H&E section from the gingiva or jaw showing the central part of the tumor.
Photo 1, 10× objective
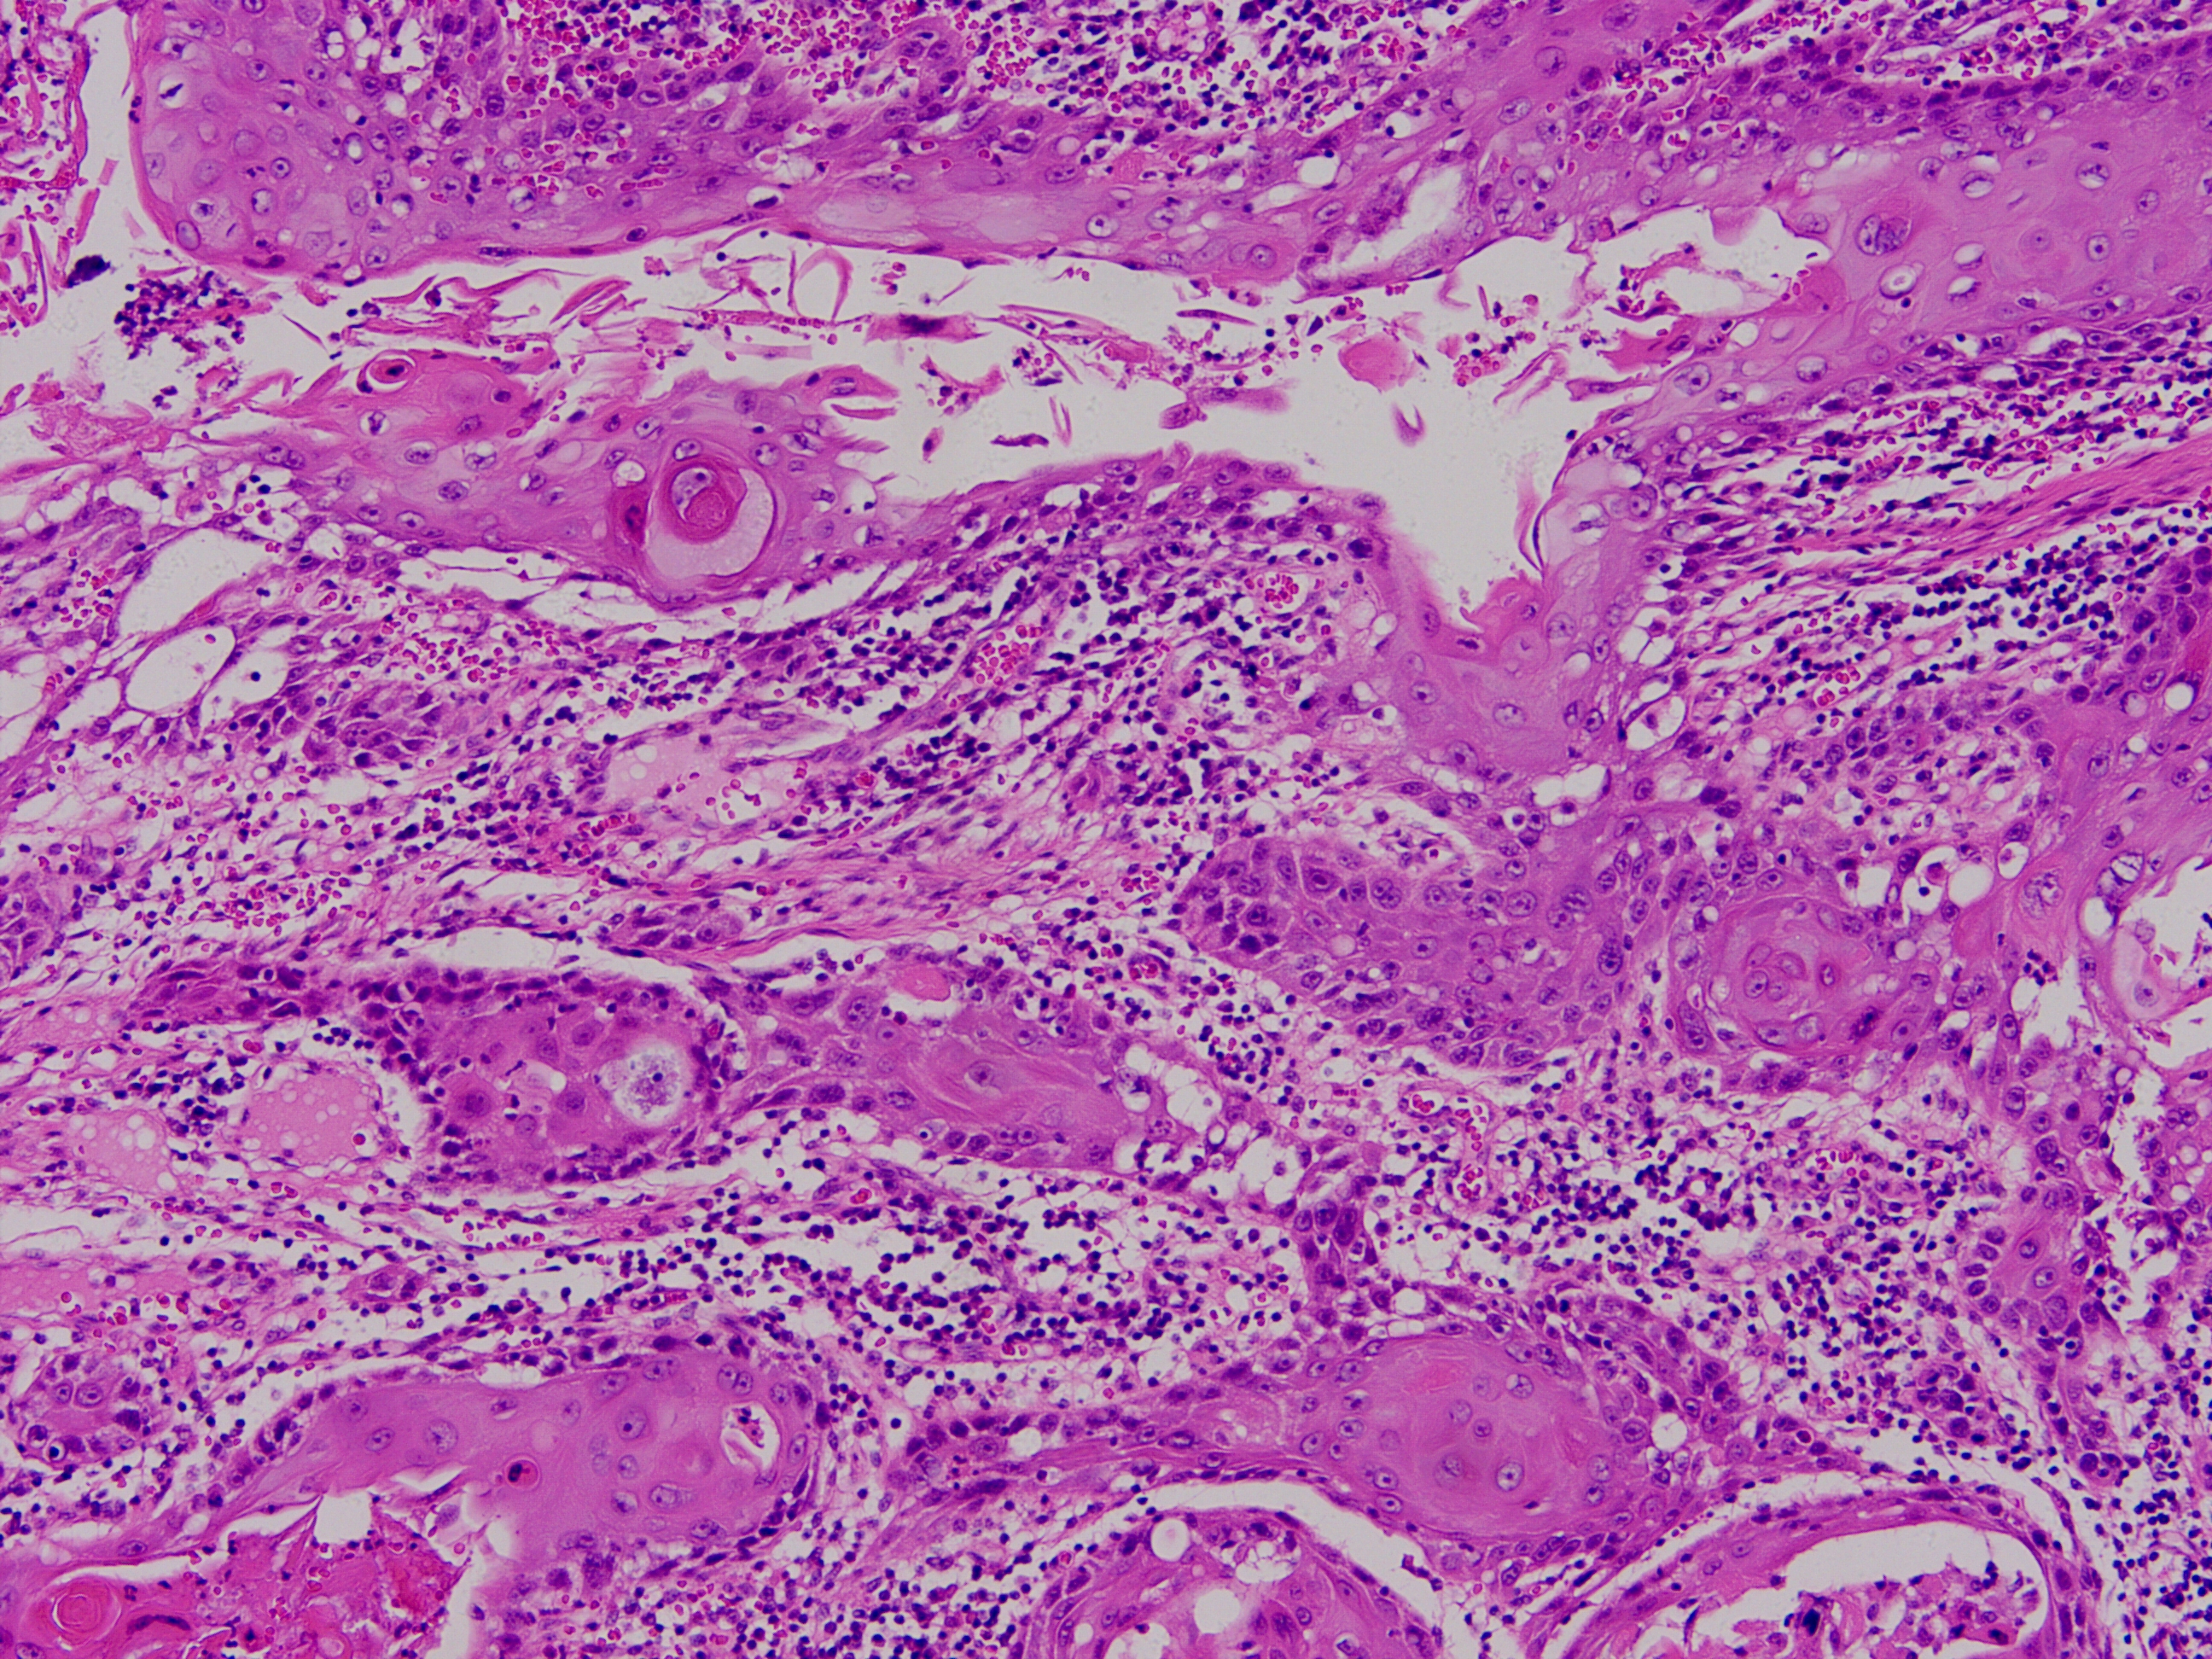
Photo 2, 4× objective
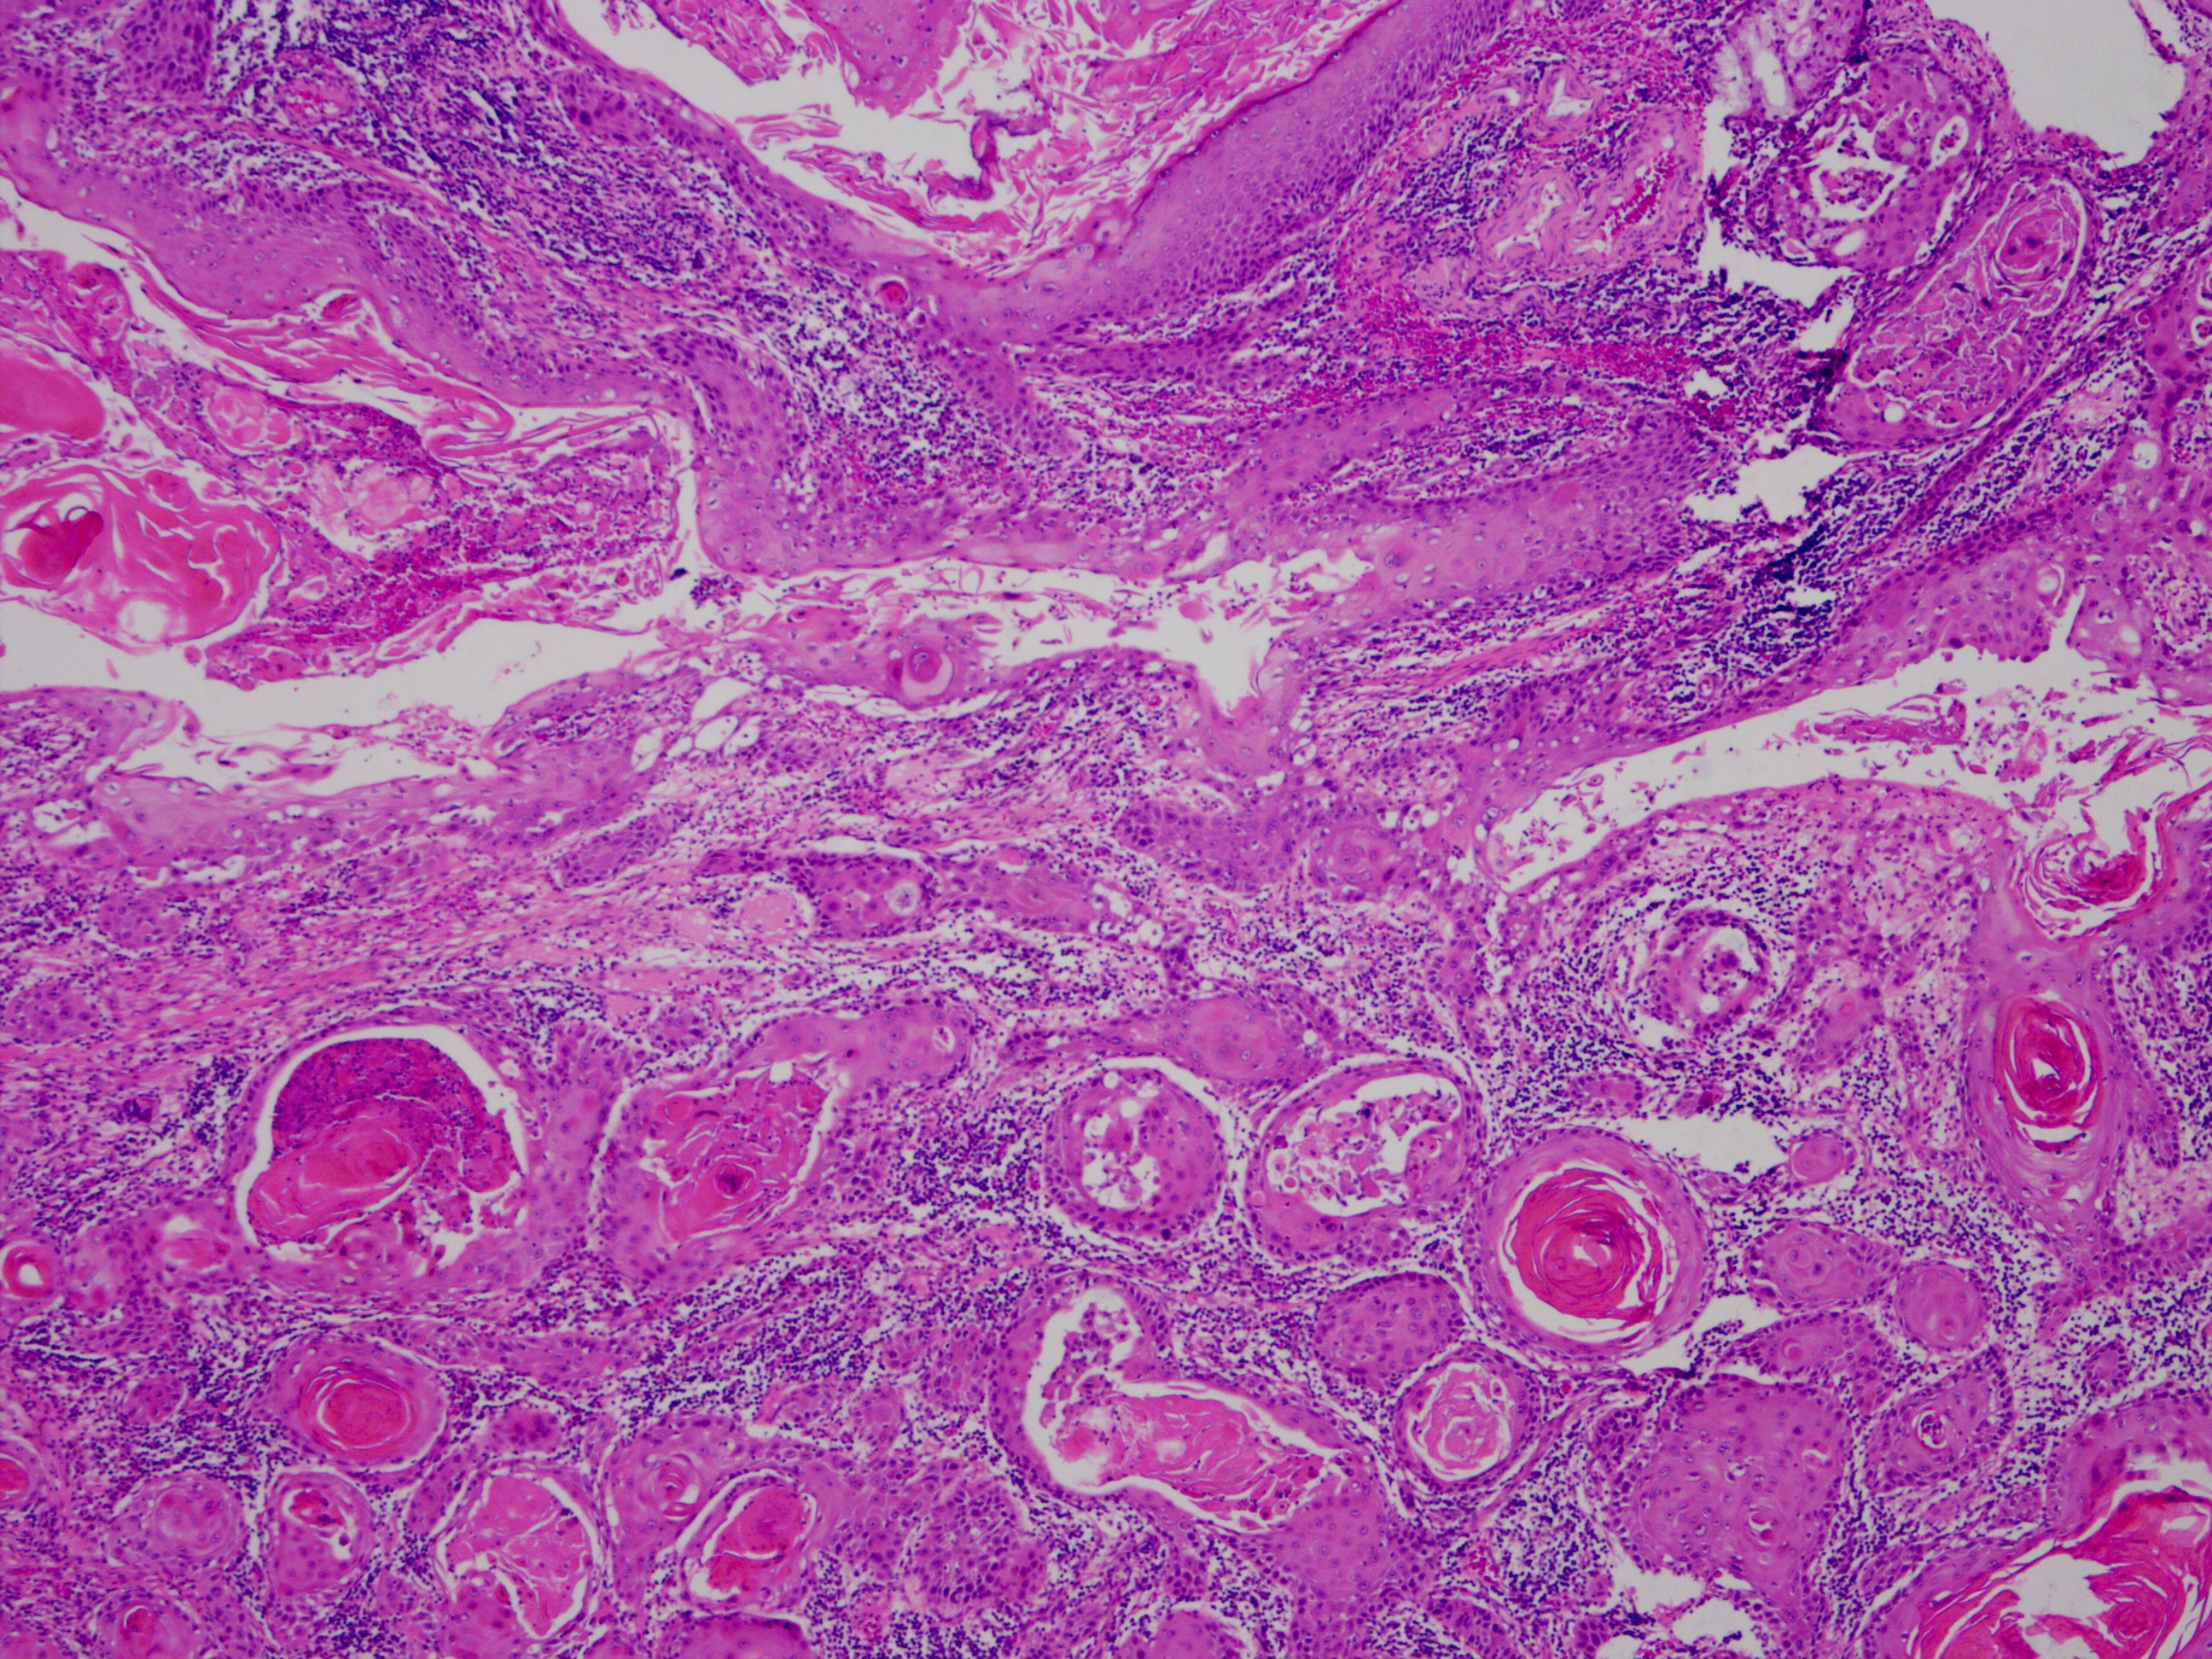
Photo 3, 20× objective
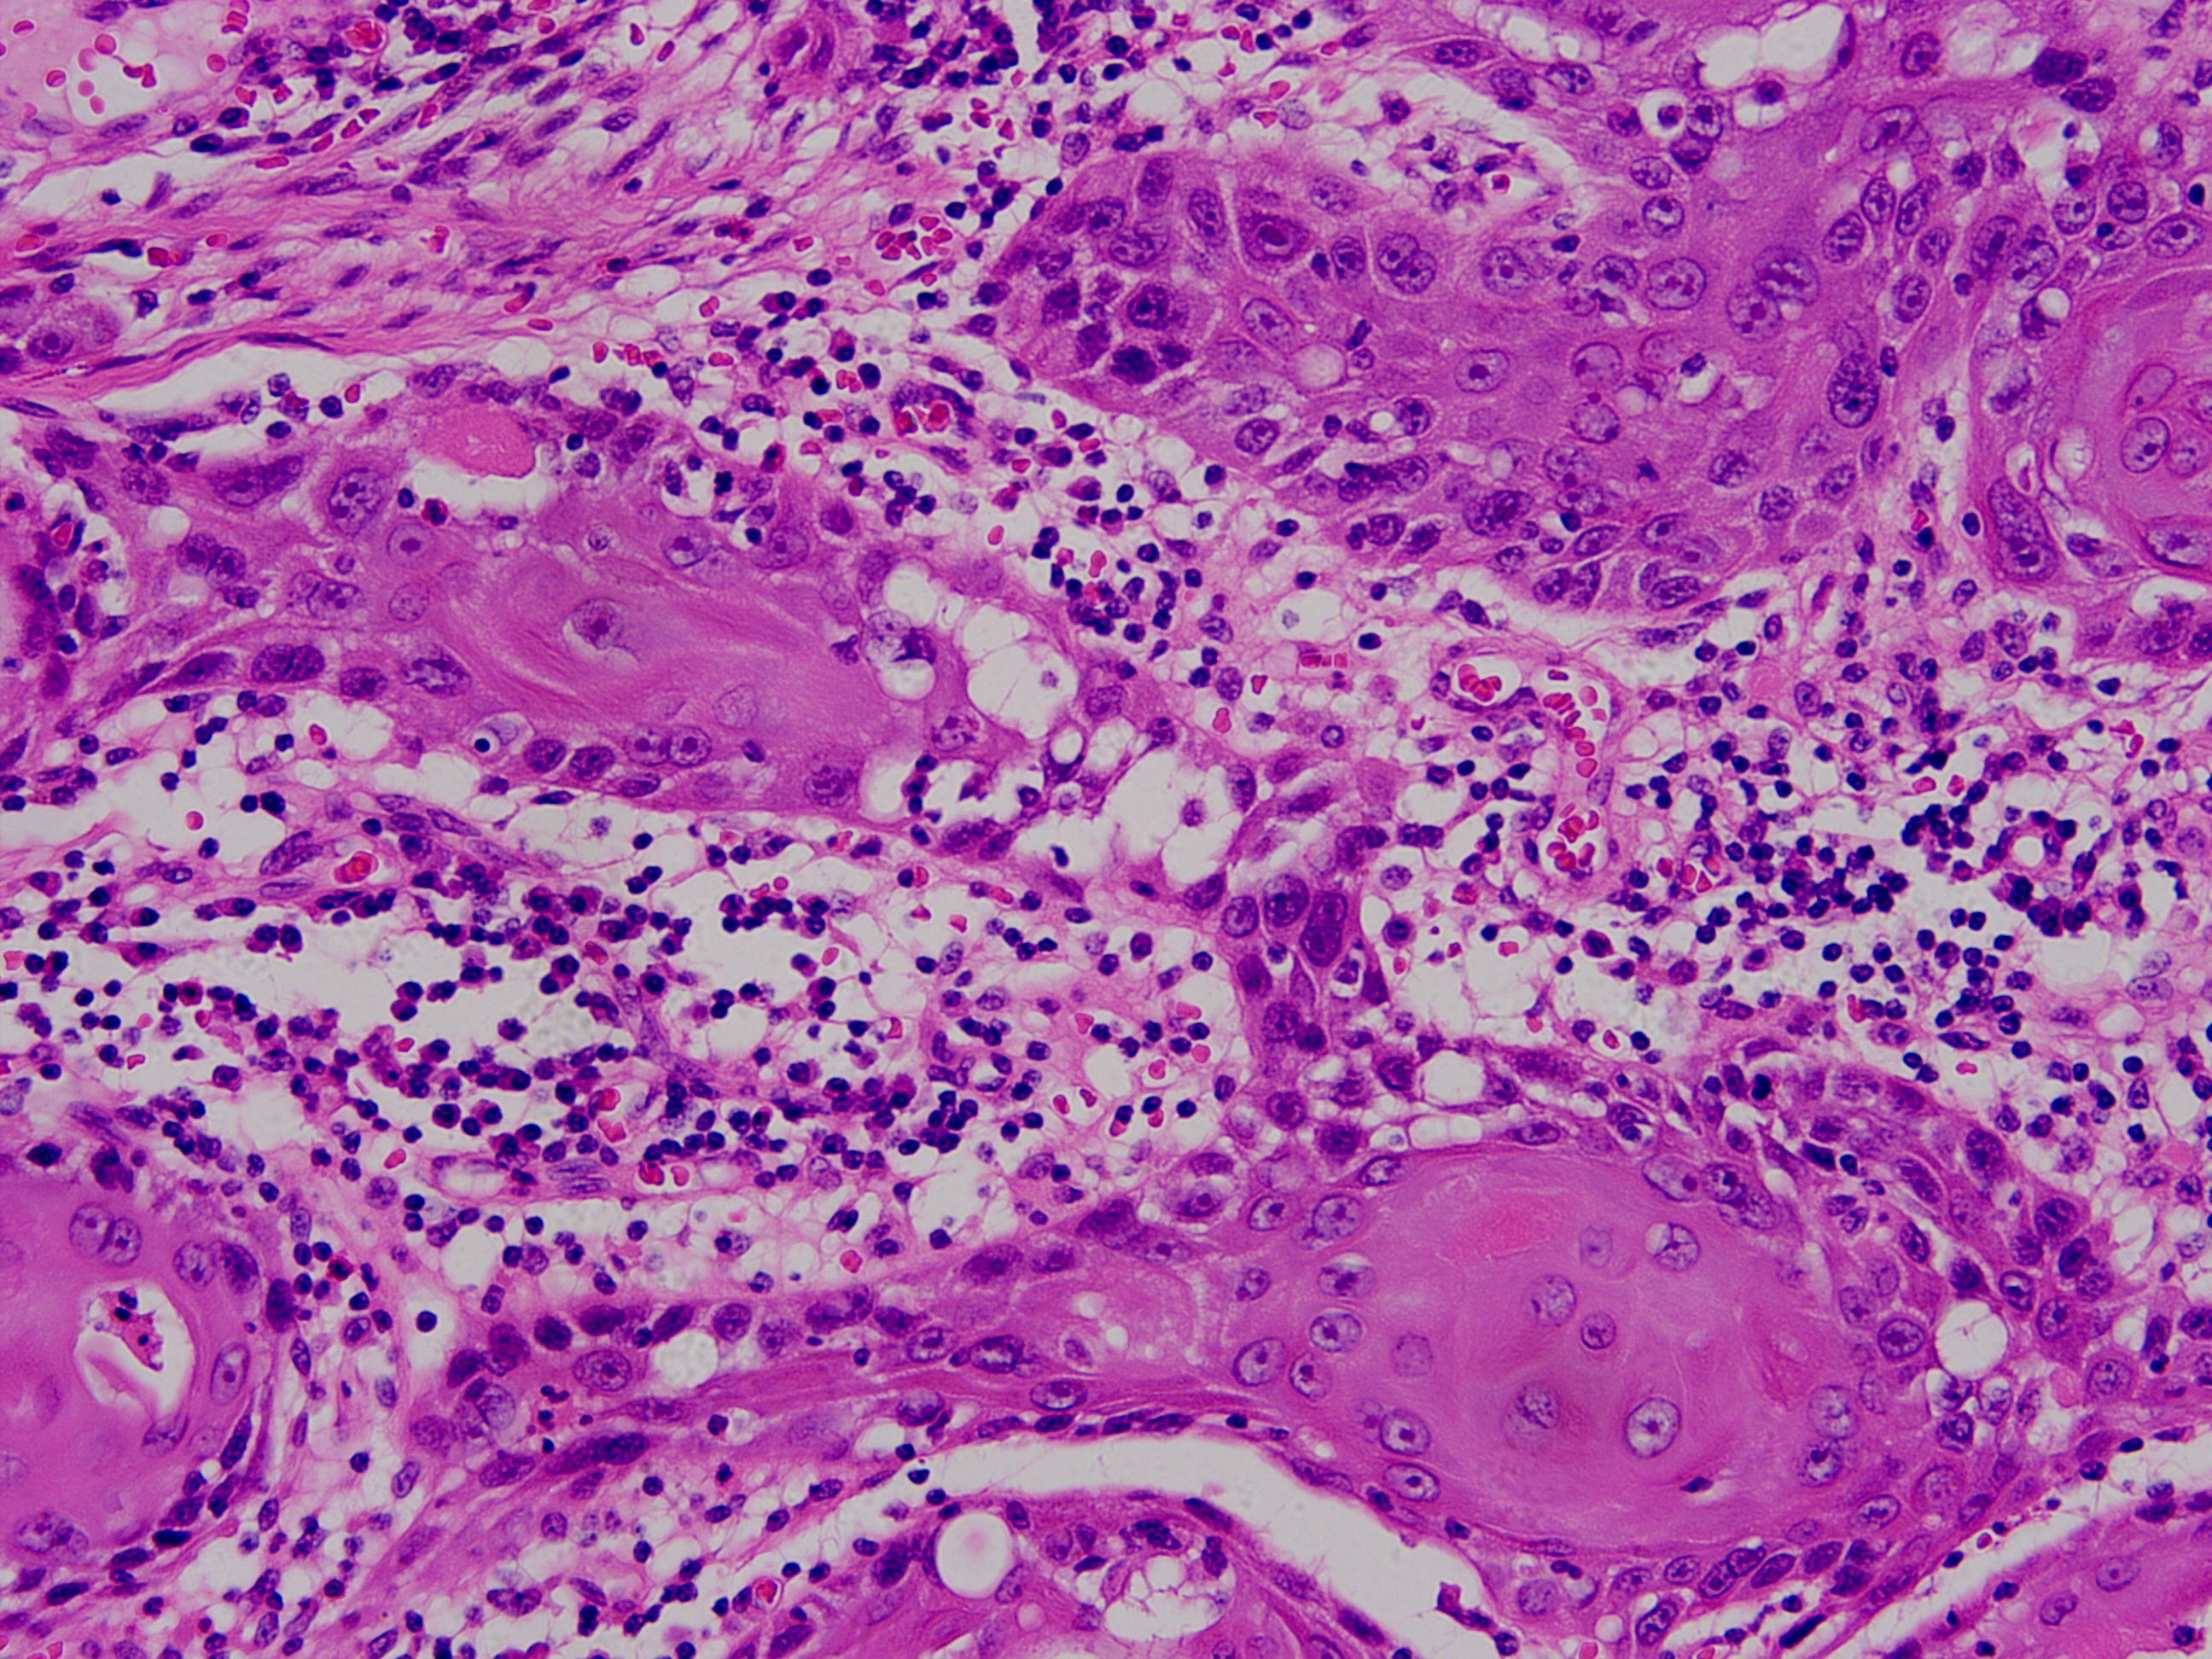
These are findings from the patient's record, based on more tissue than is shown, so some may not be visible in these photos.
Diagnosis: squamous cell carcinoma
Histologic grade: well differentiated
Perineural invasion: not recorded
Vascular invasion: not recorded
Lymph node metastasis: not recorded
Surgical margin: negative